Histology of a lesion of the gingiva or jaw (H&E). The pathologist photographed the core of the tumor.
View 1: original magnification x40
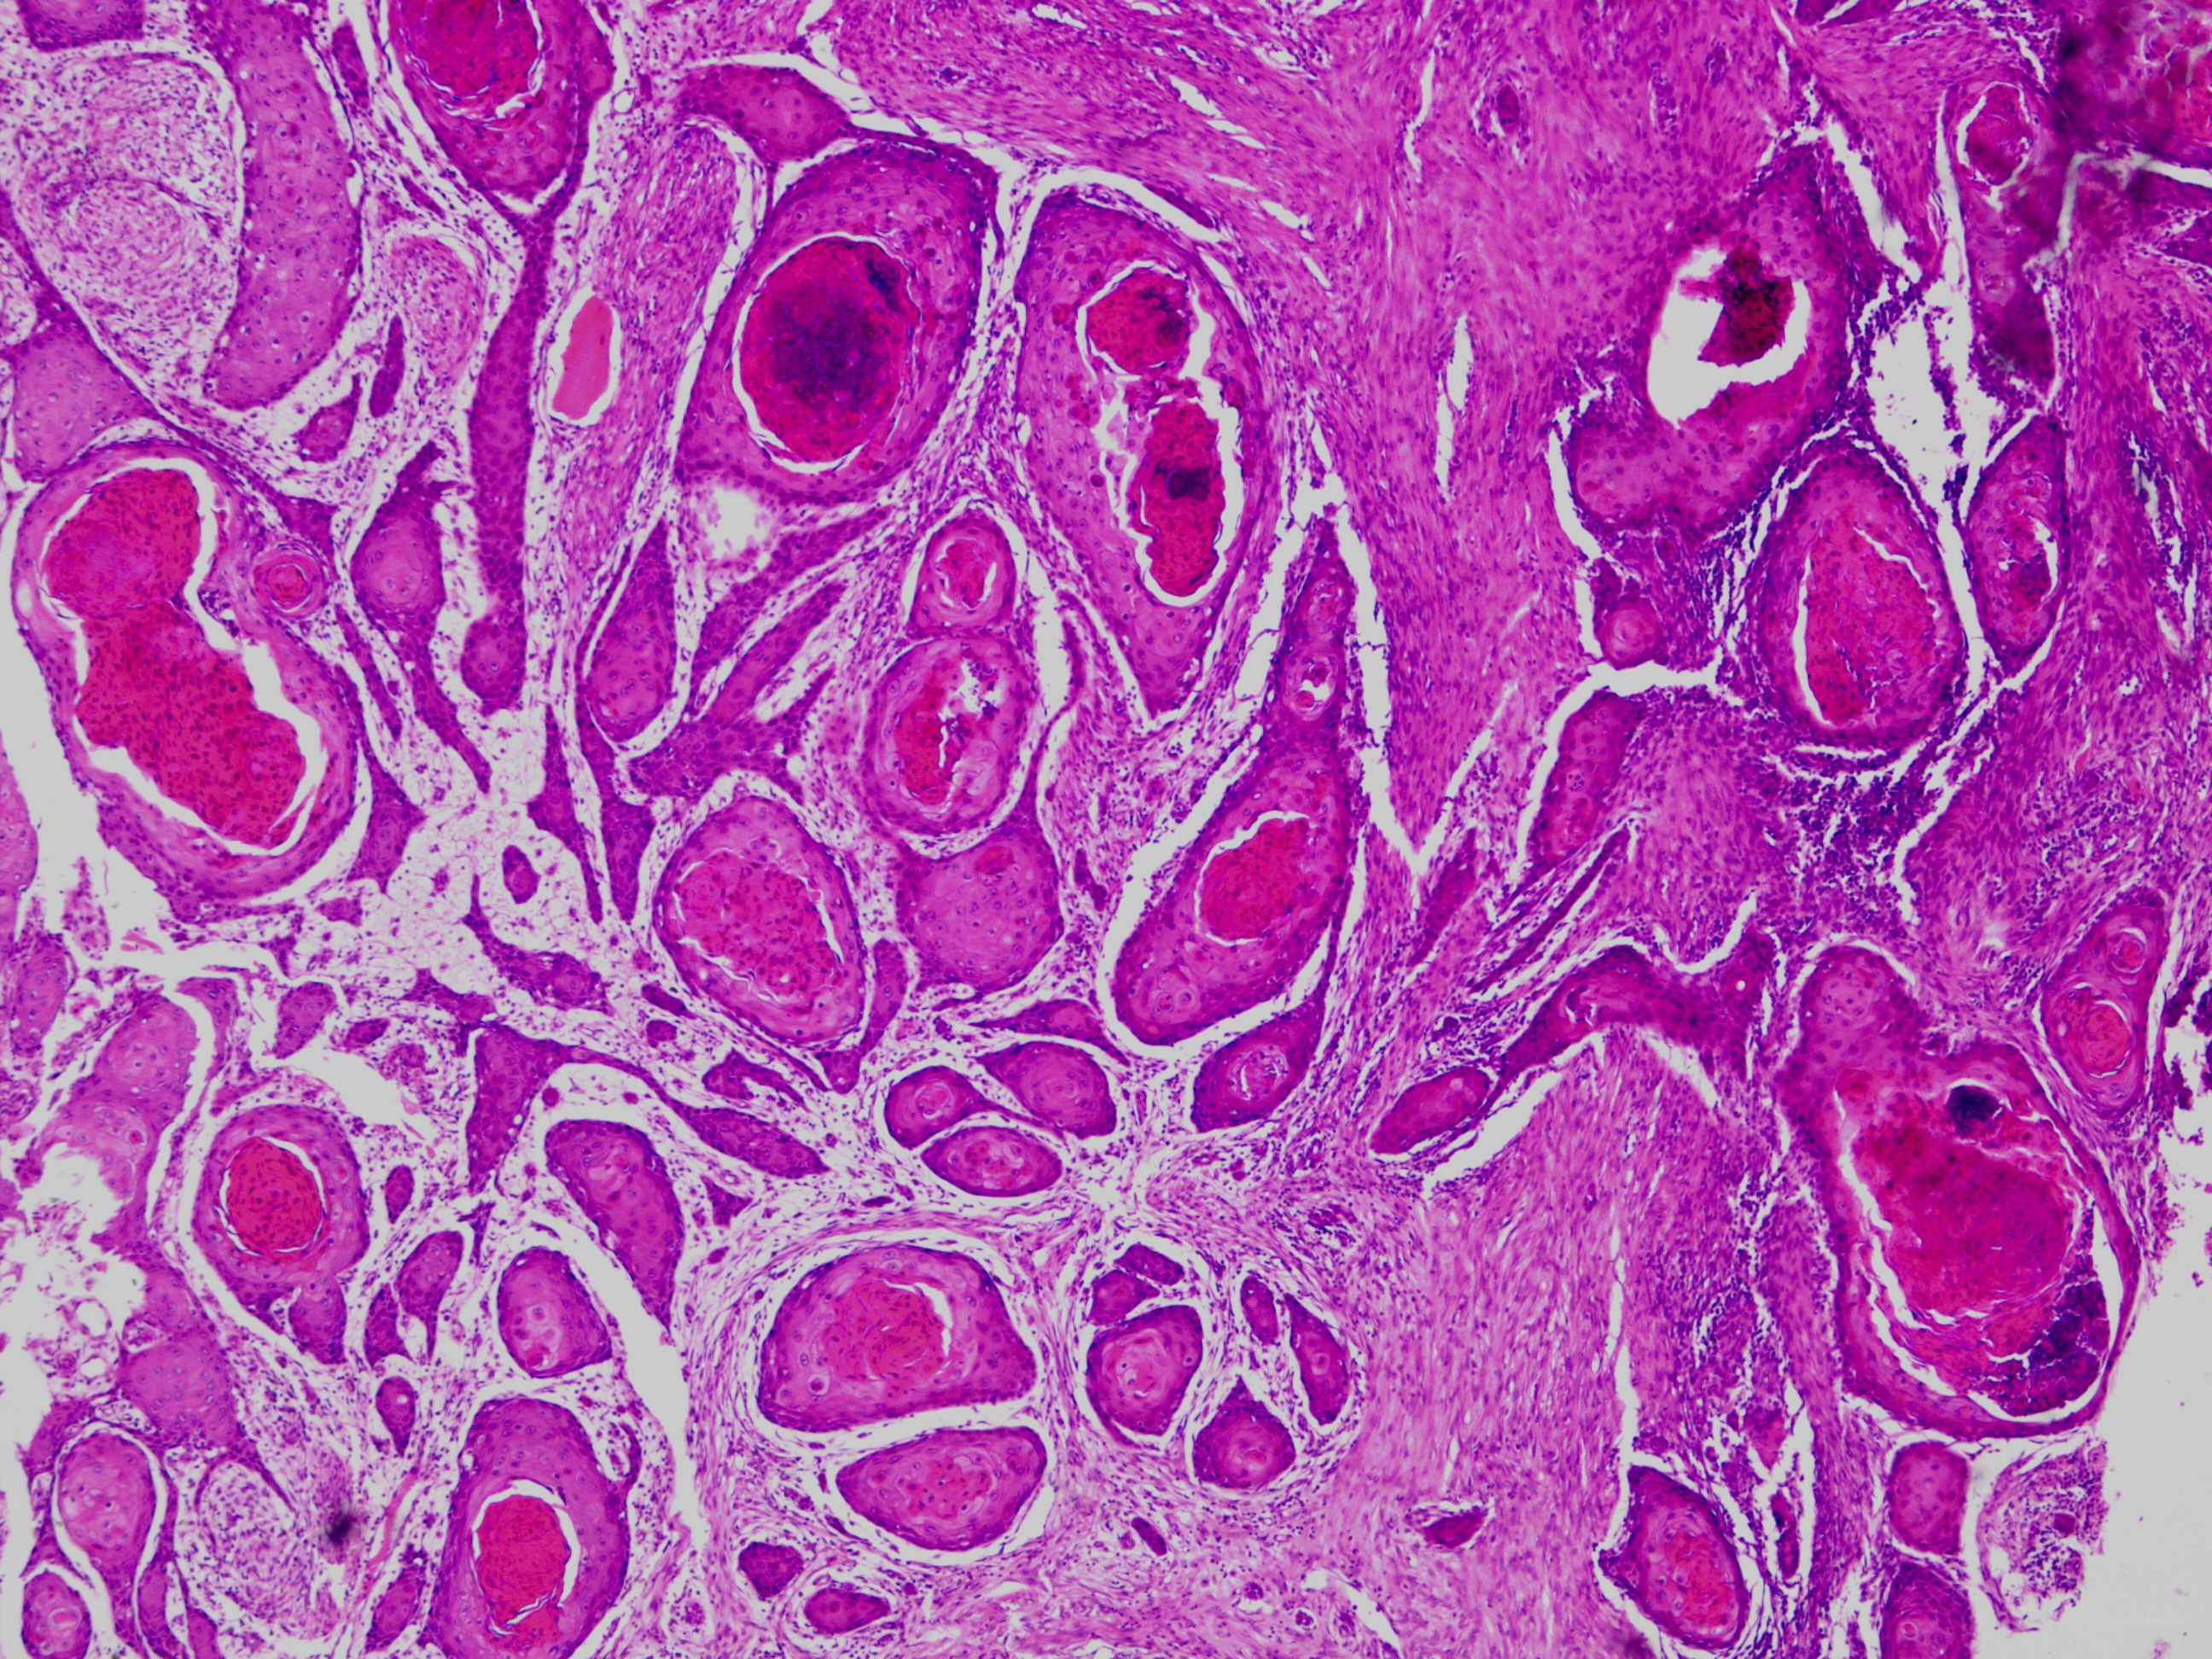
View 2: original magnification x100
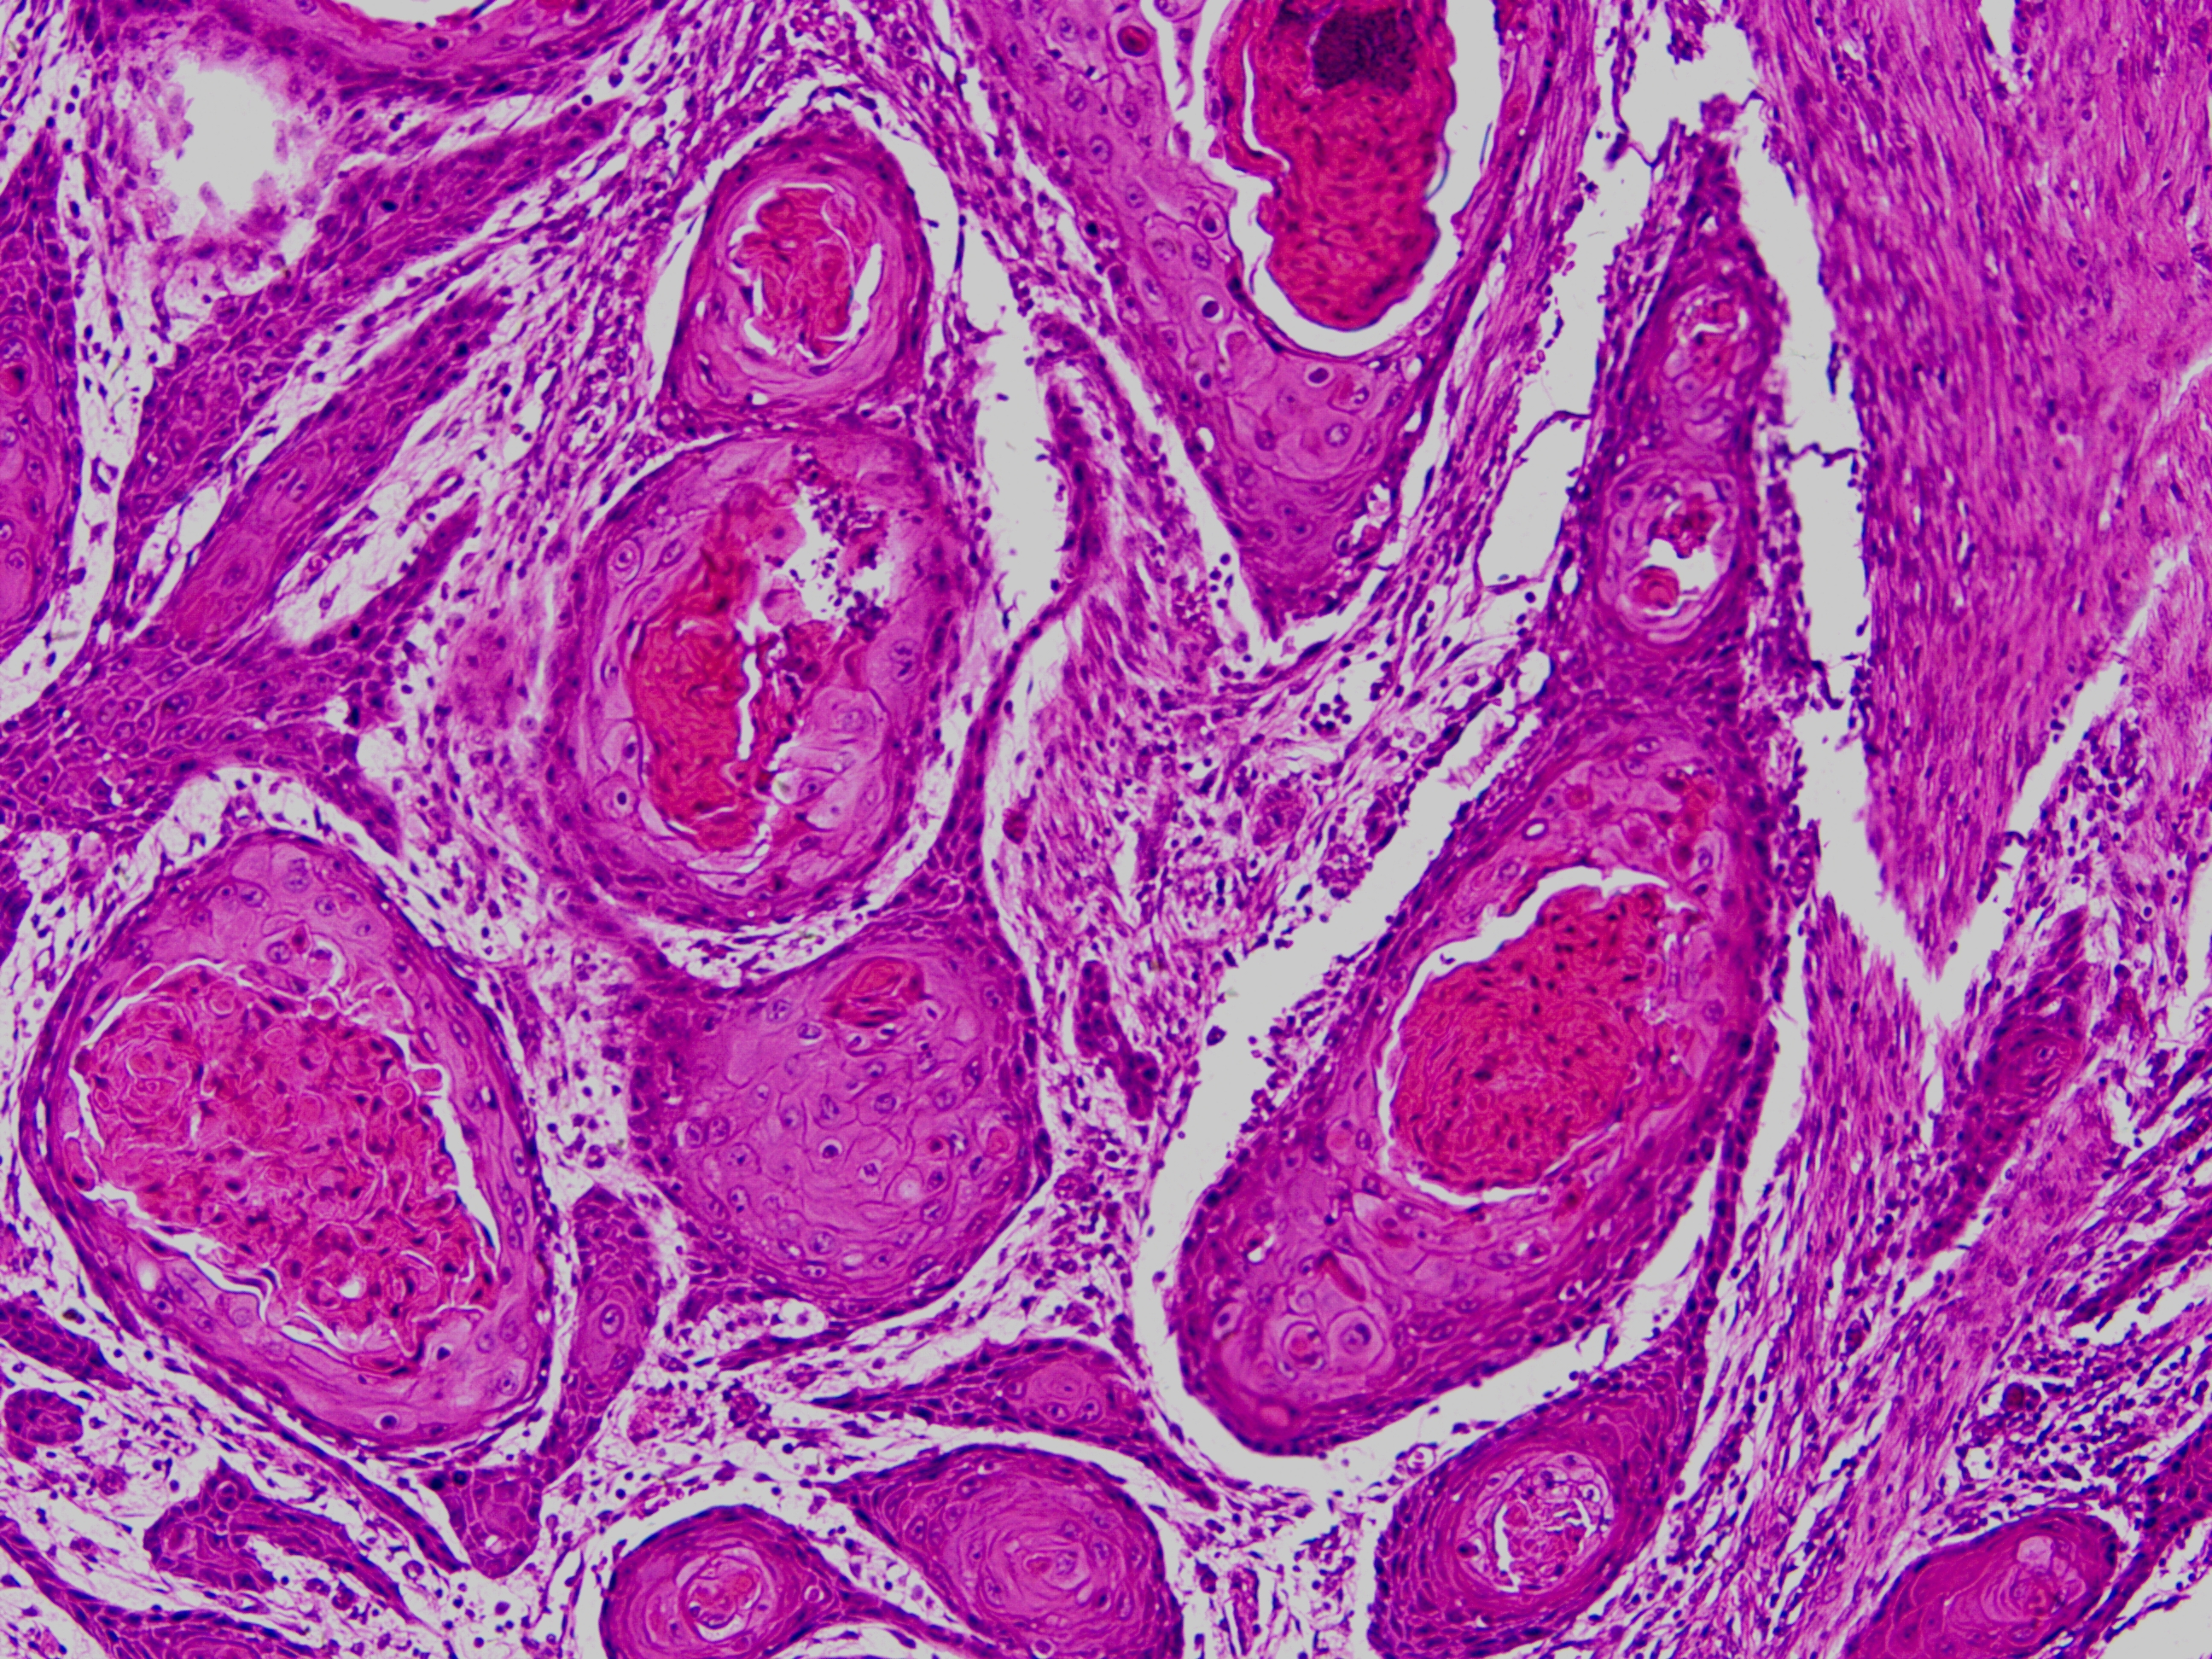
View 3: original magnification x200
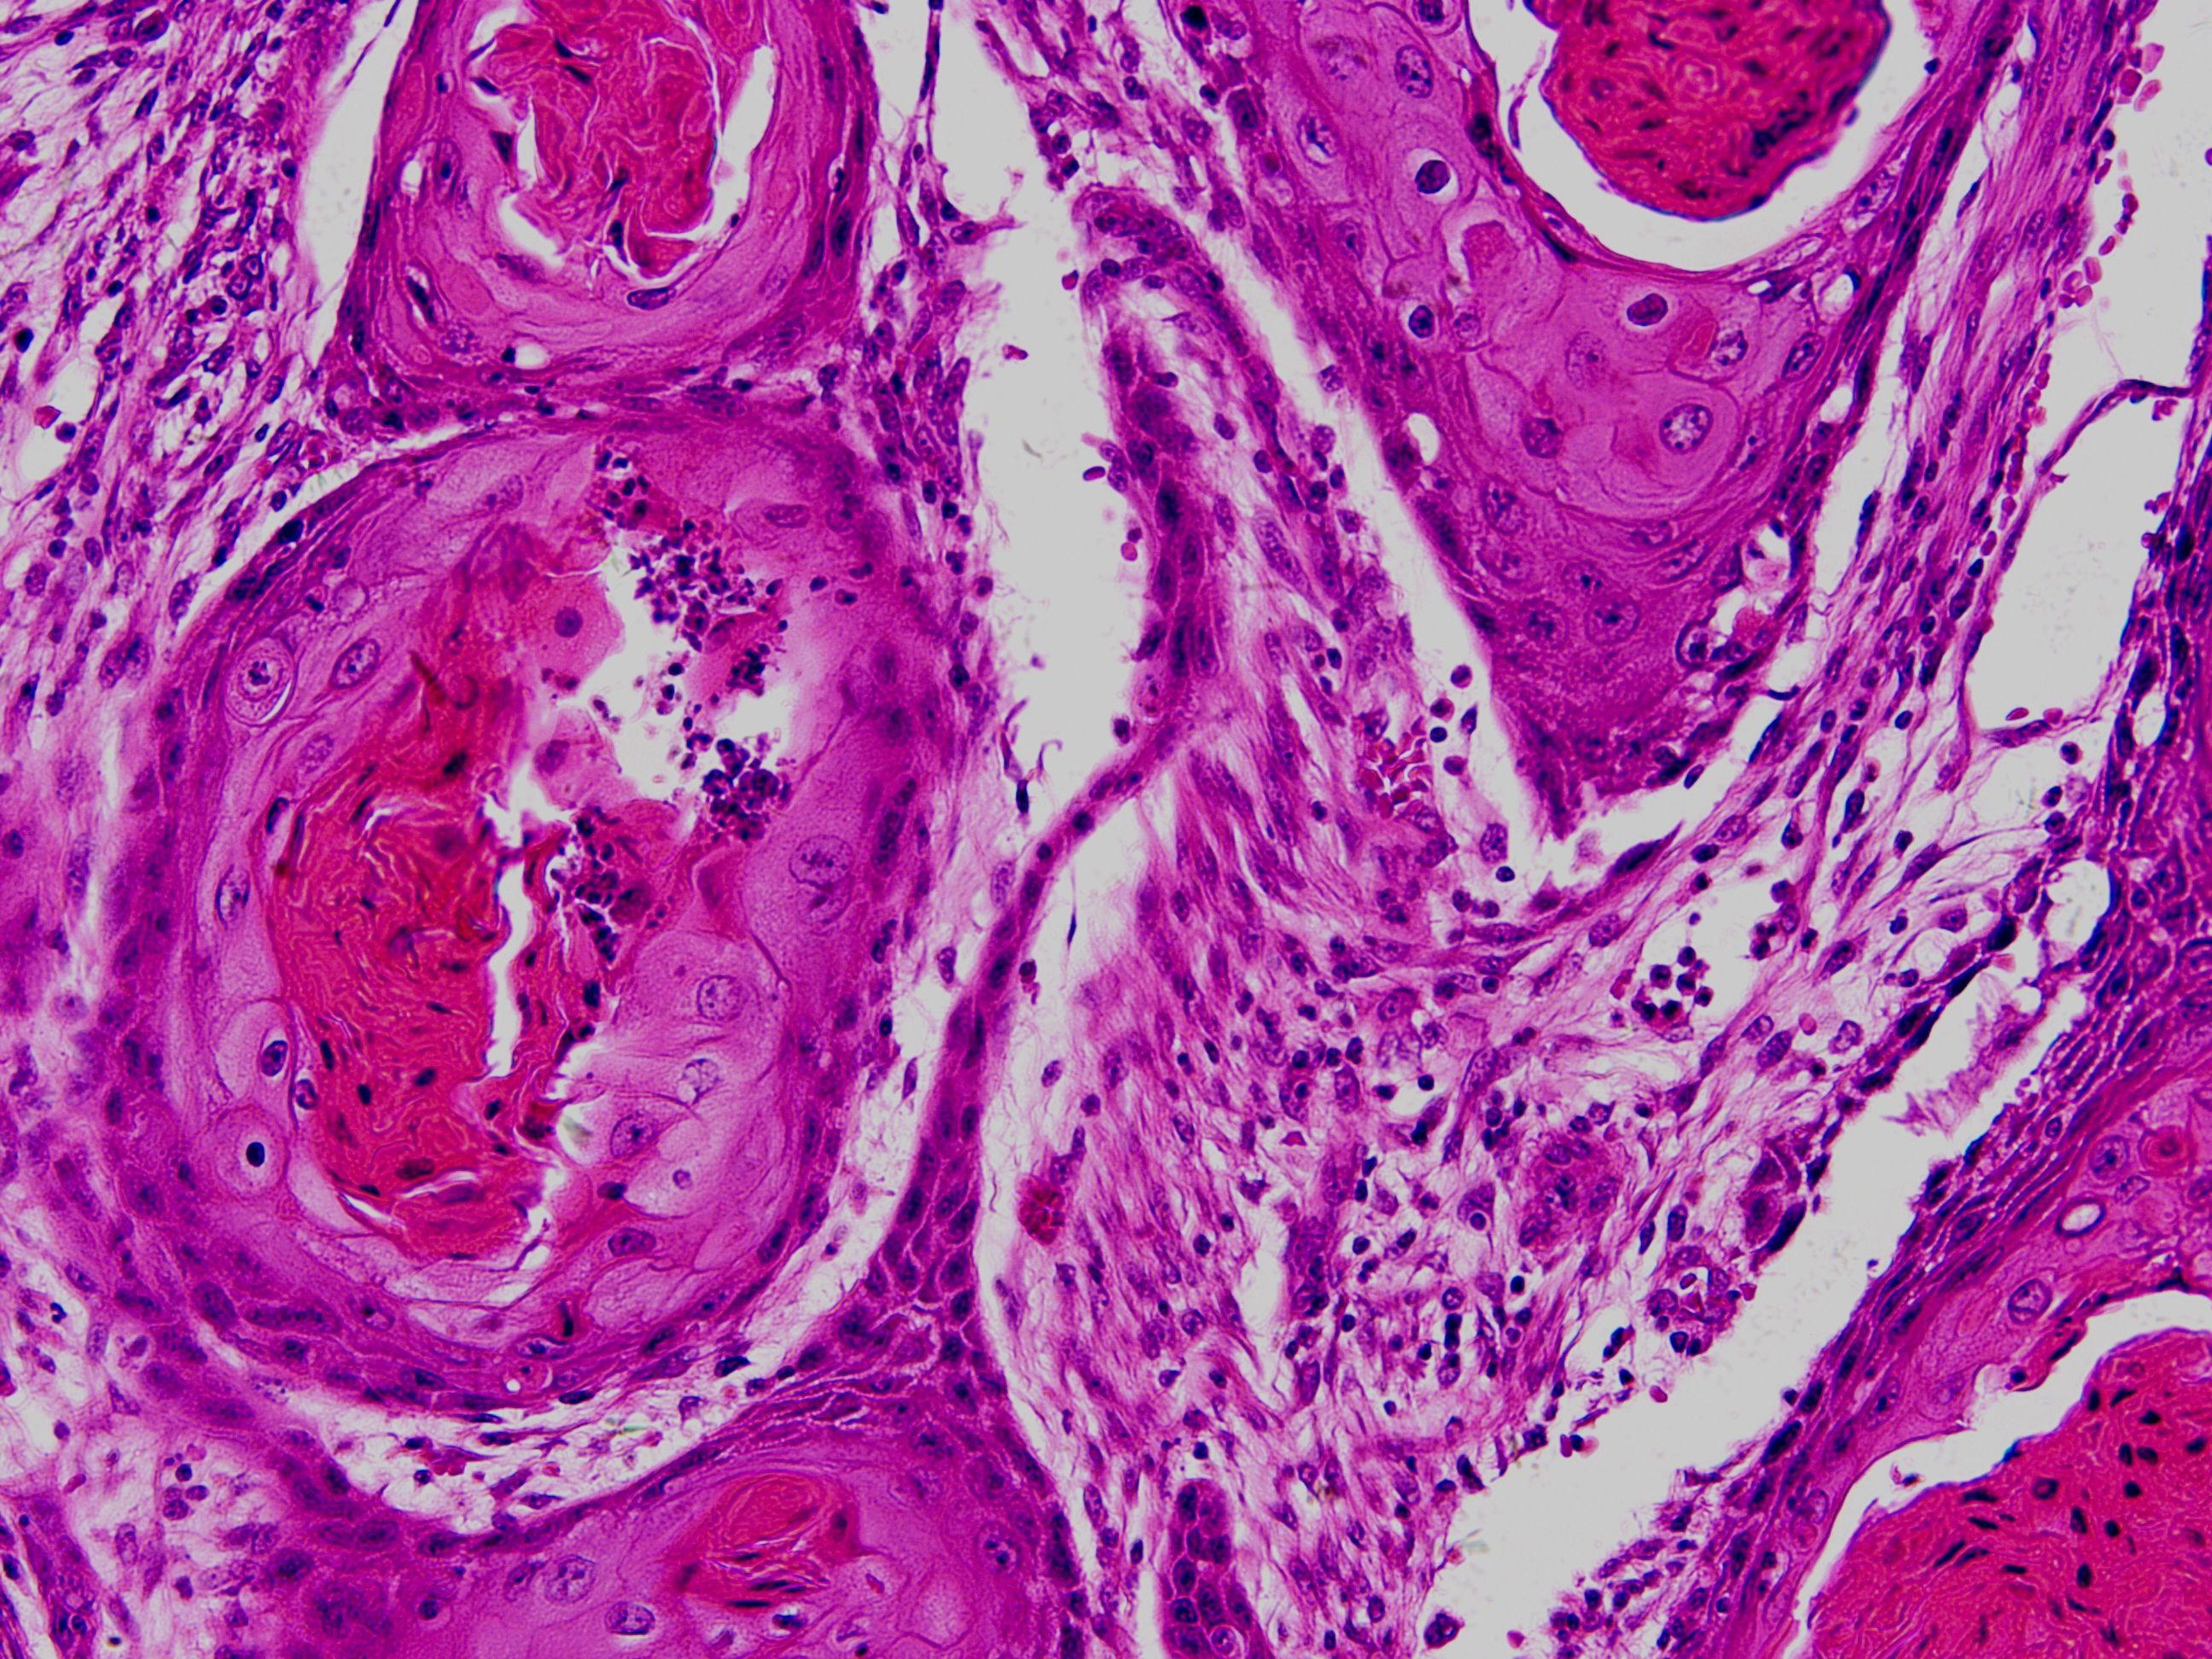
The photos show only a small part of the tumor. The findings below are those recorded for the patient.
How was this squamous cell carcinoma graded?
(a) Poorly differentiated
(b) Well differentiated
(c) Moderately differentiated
Answer: (c) Moderately differentiated.
No evidence of vascular invasion, perineural invasion or metastasis to head and neck lymph nodes is recorded. The surgical margin was clear of tumor.